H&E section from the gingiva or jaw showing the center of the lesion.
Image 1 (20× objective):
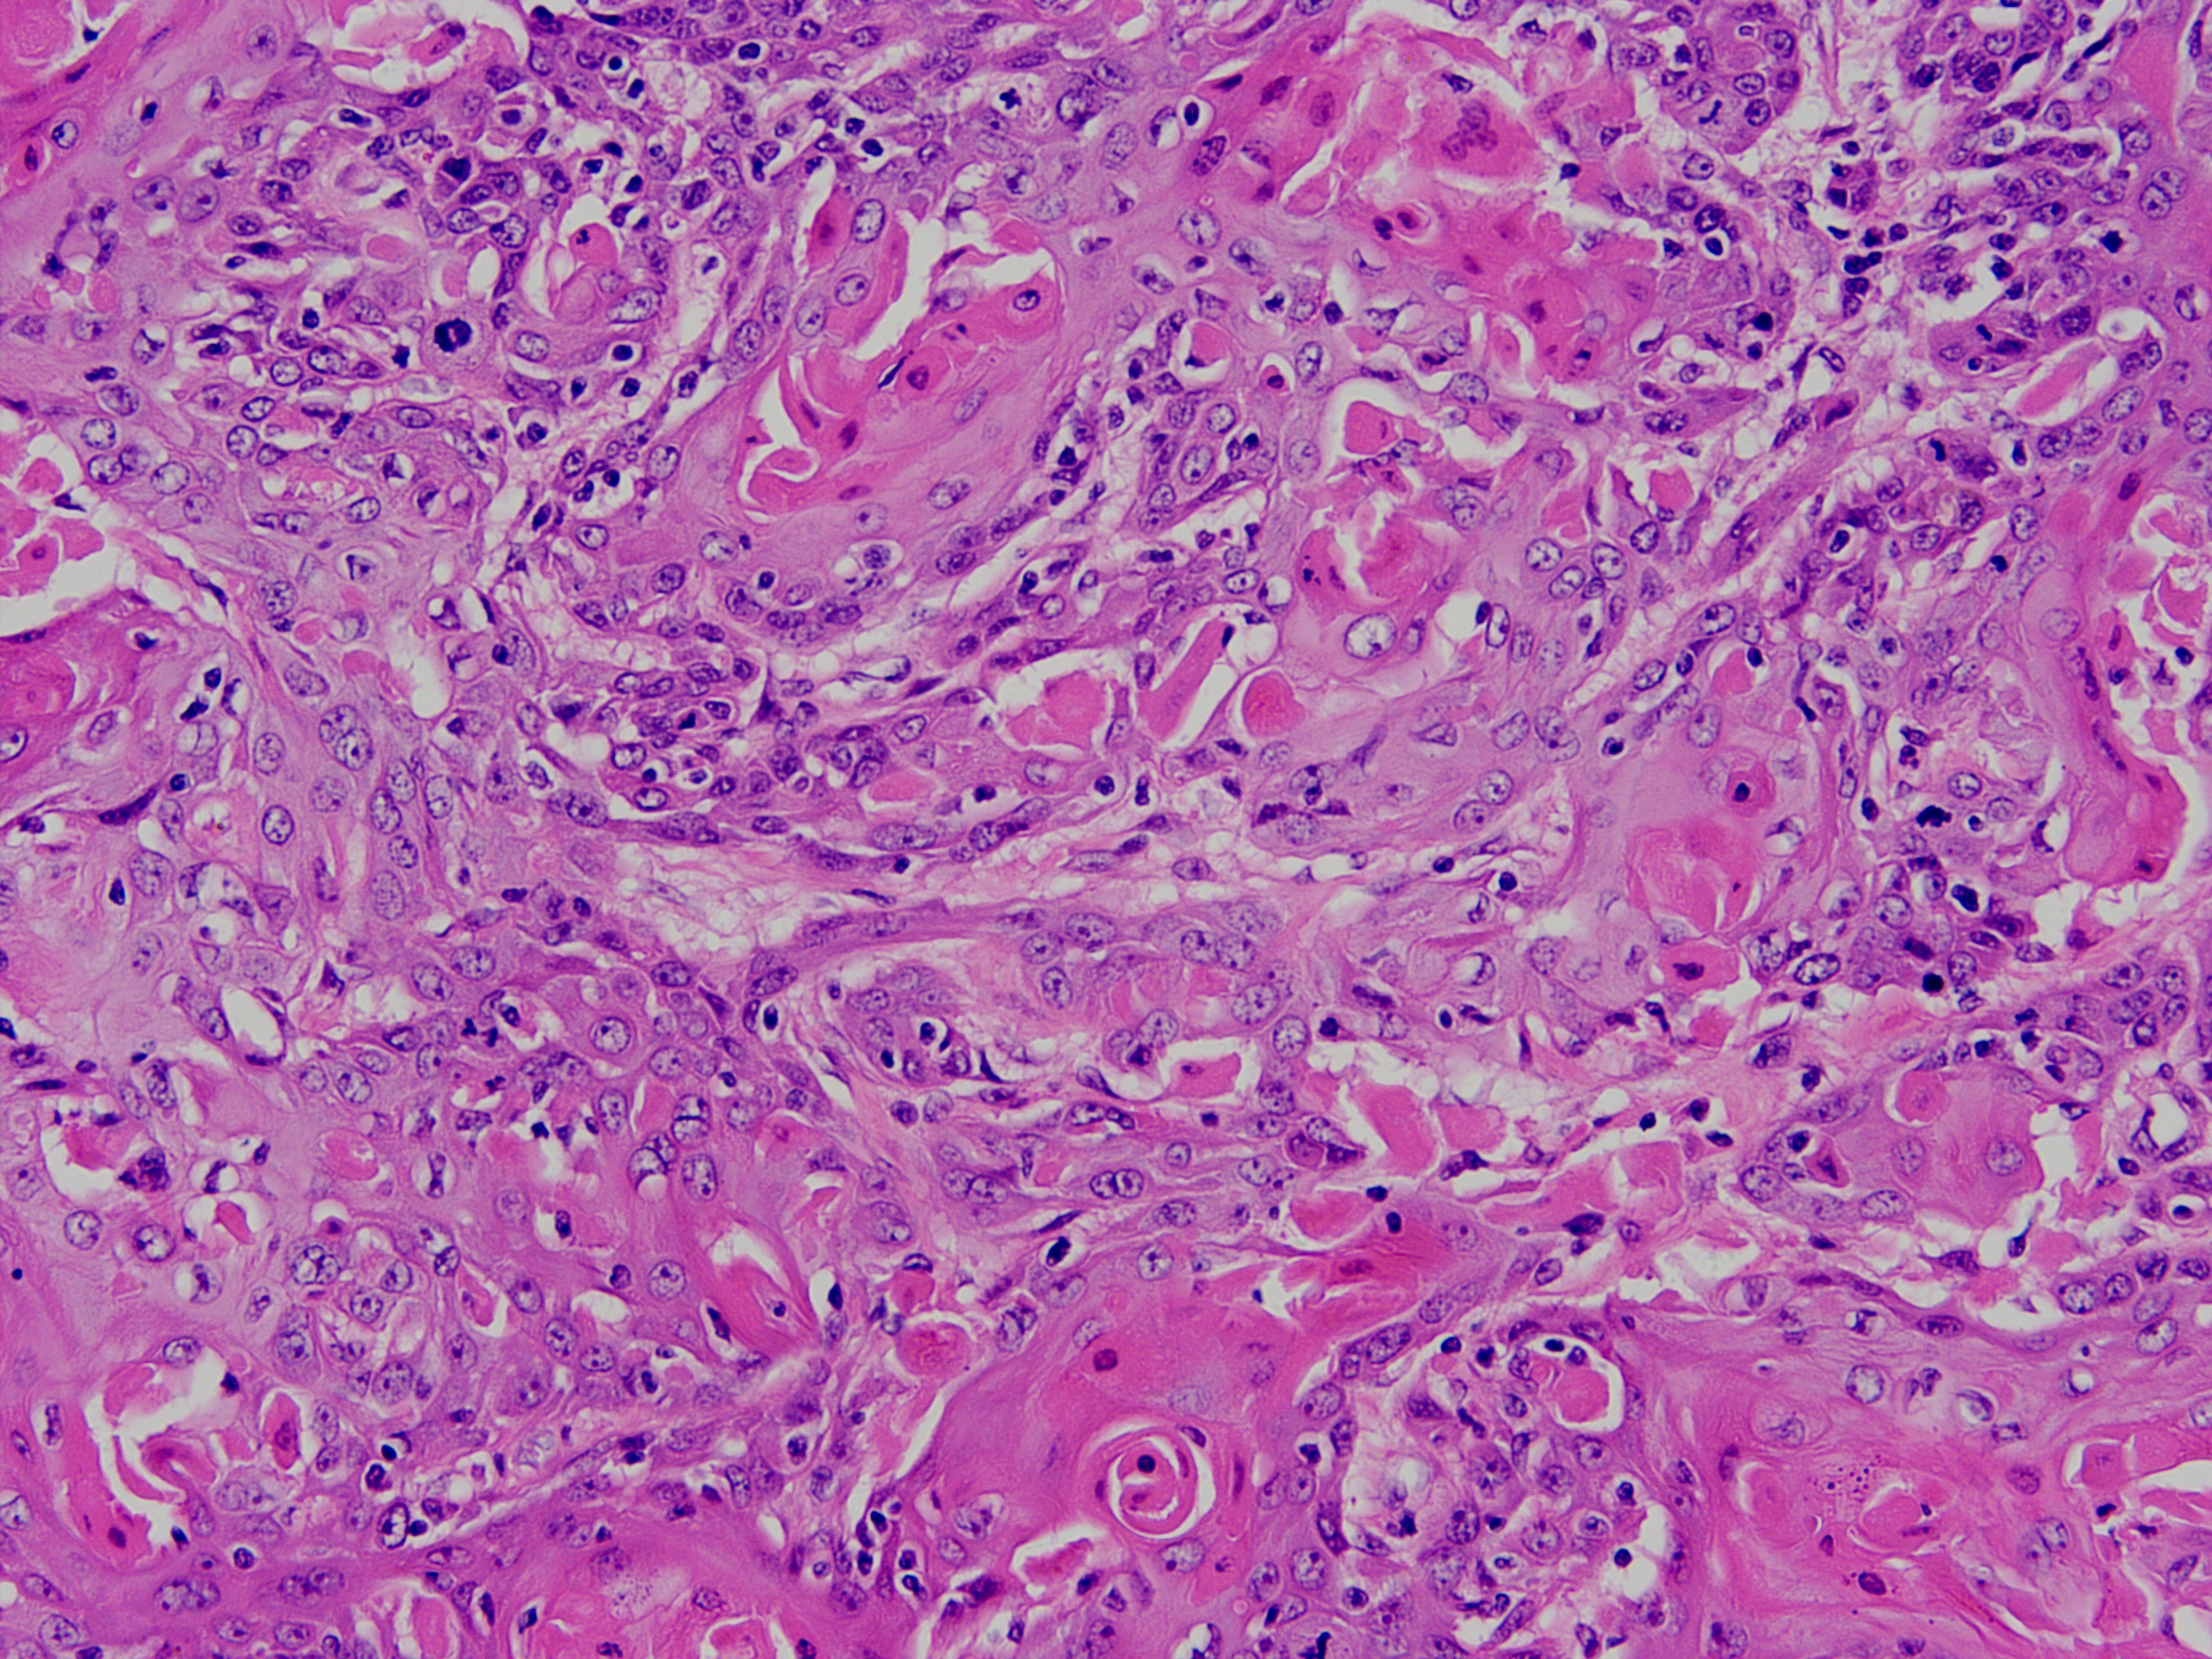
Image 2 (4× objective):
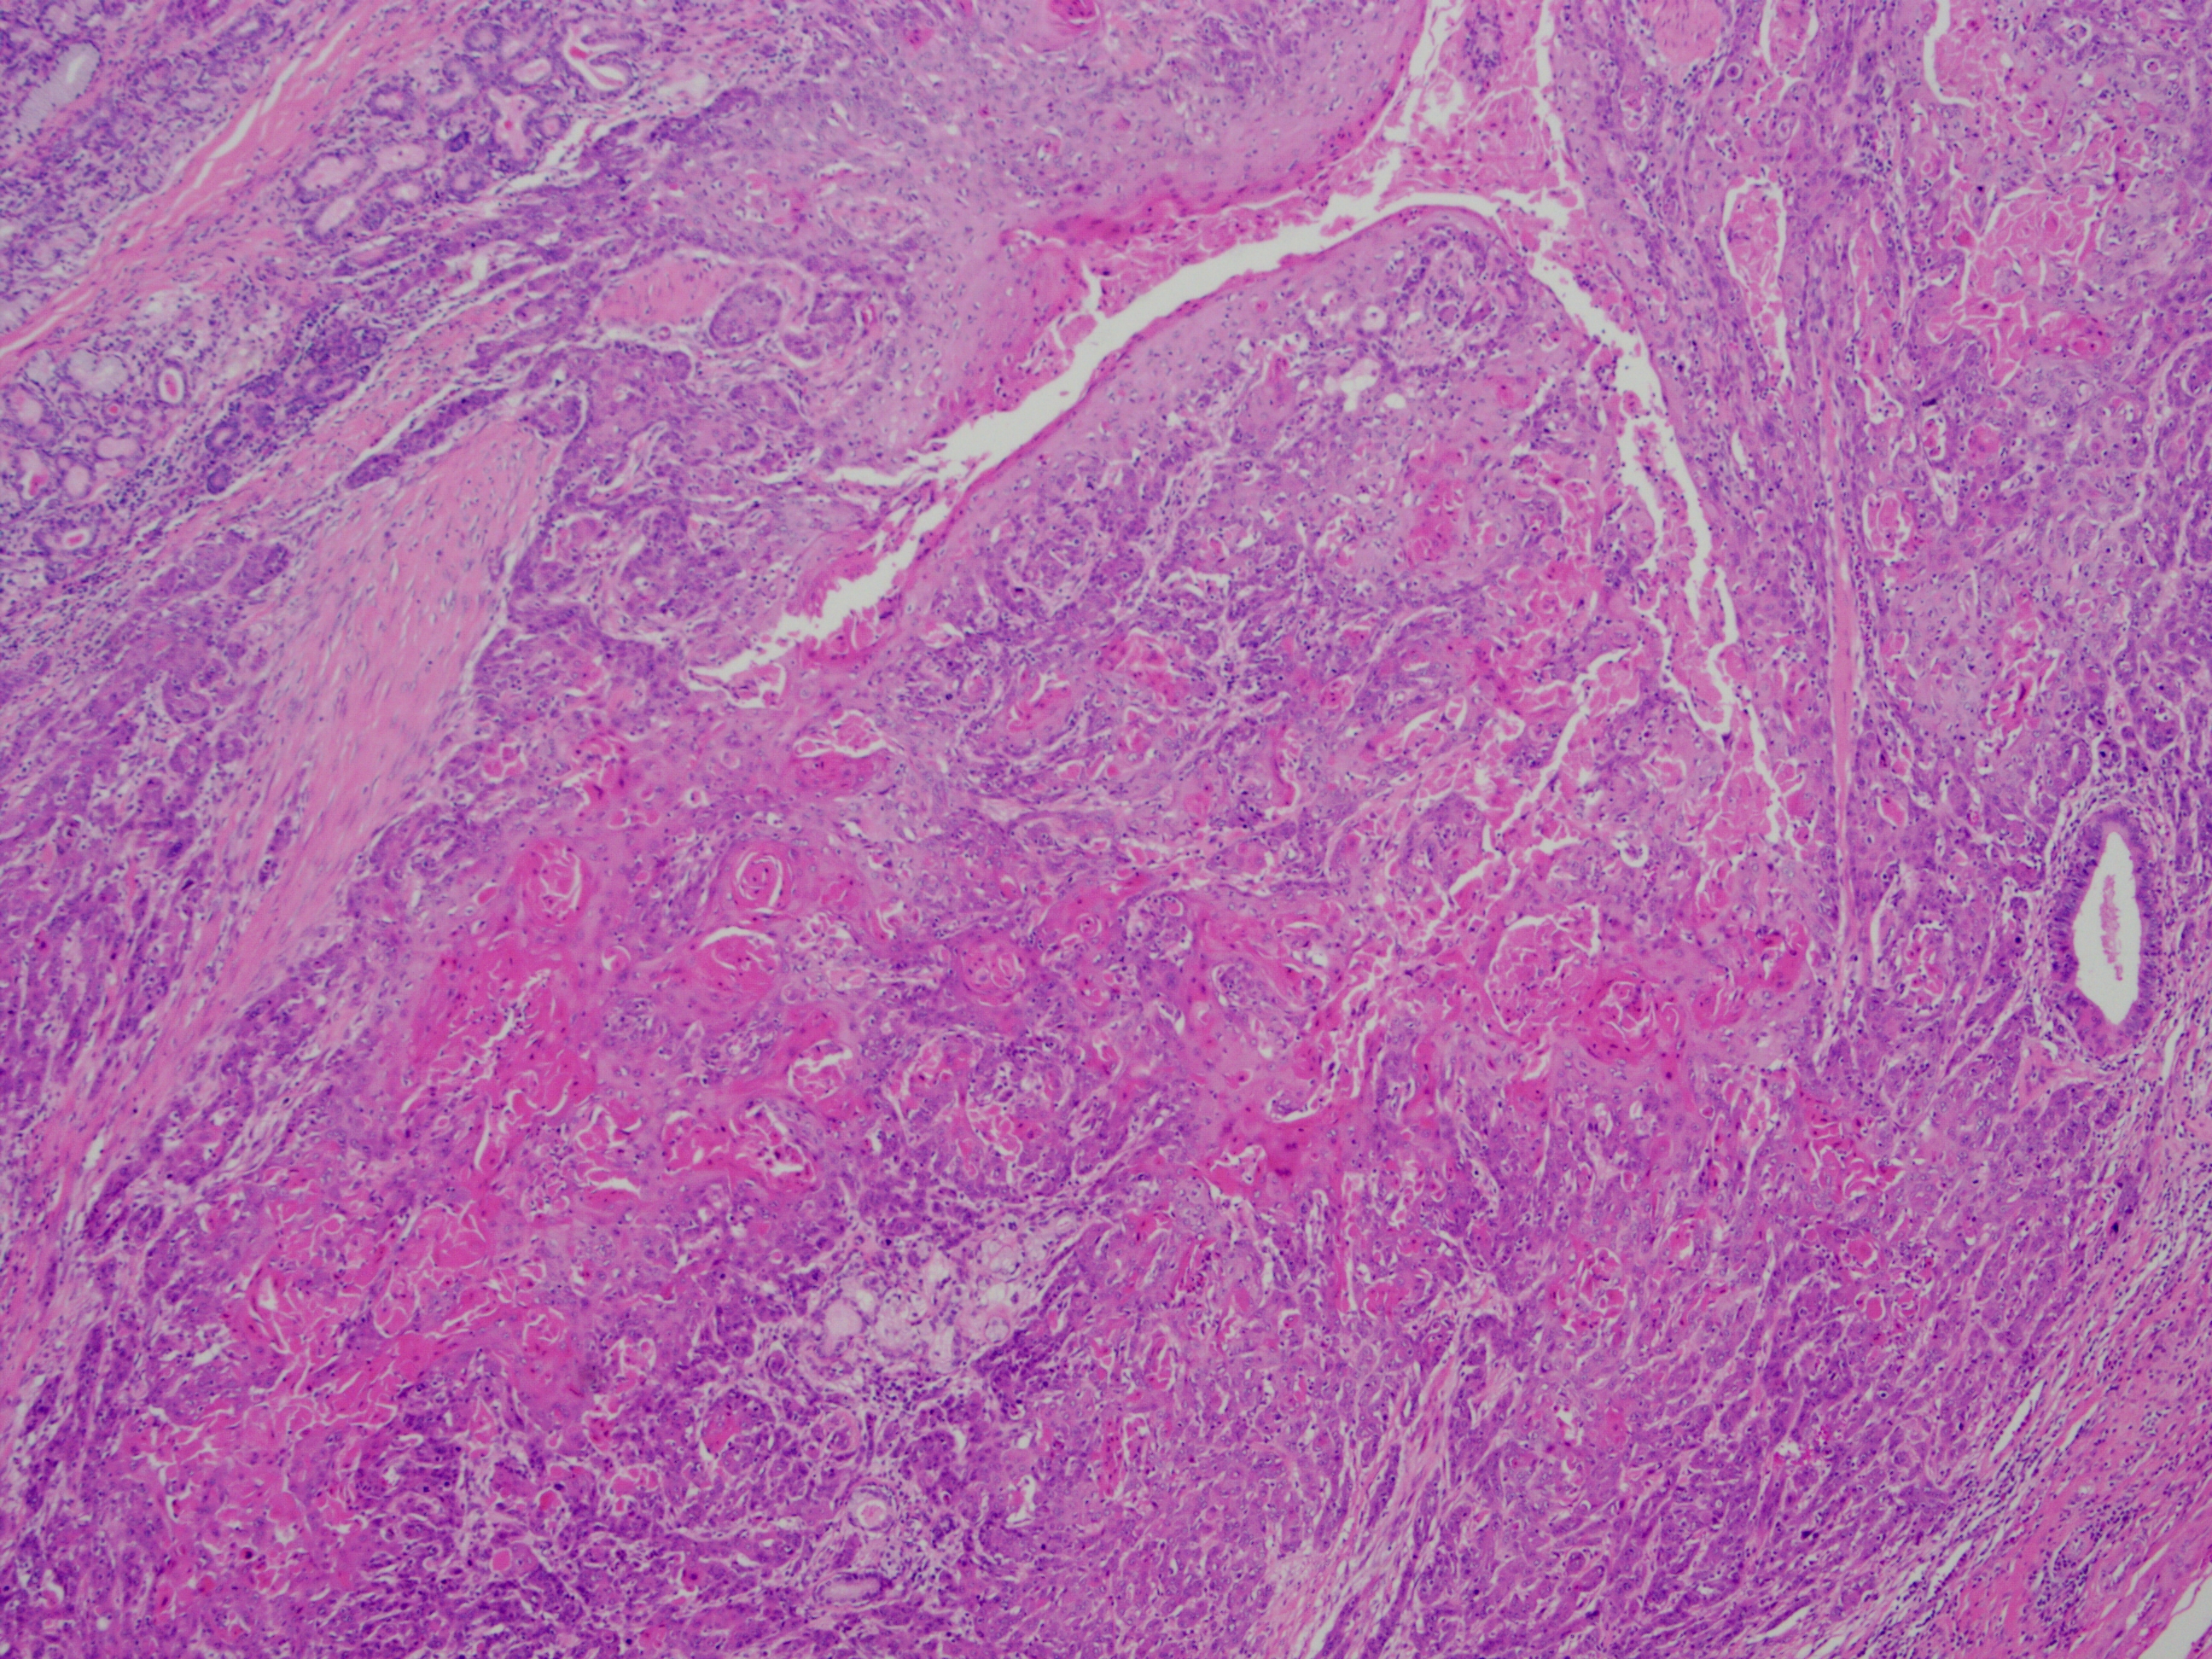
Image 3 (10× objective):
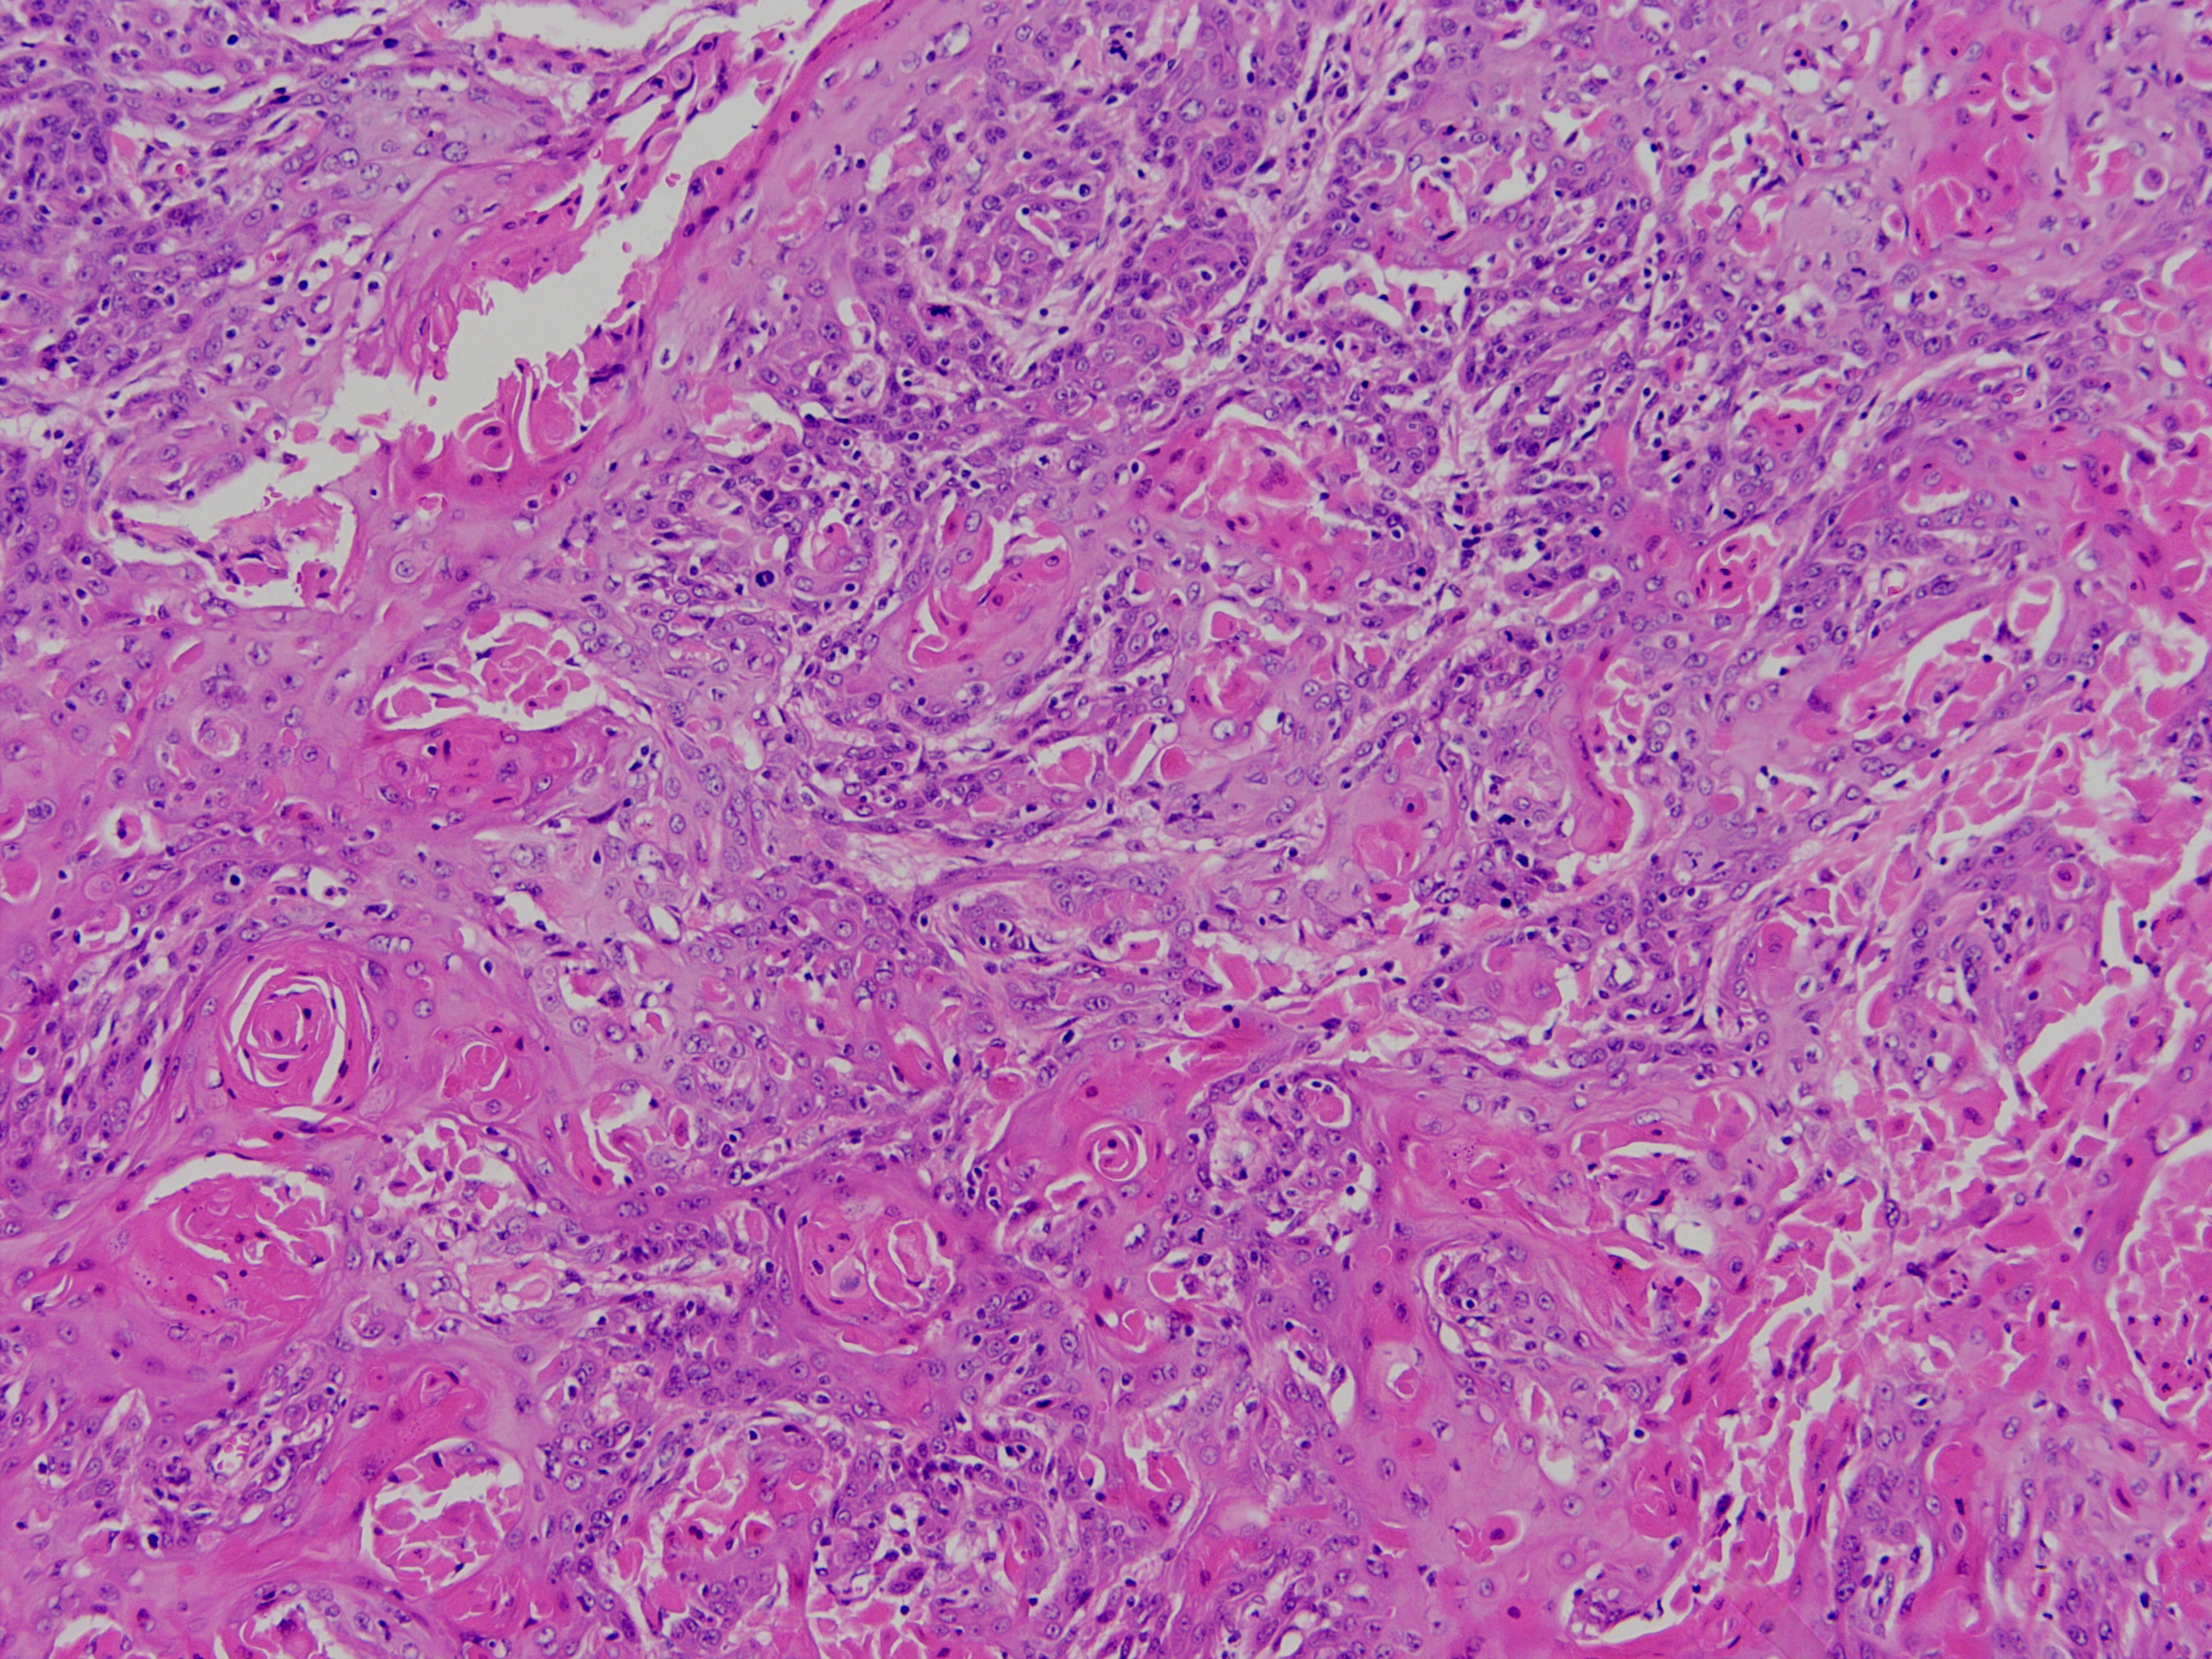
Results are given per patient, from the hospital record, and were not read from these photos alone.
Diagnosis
Moderately differentiated squamous cell carcinoma of the gingiva or jaw.
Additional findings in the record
The record also documents perineural invasion and metastasis to head and neck lymph nodes. The record does not list vascular invasion. The resection margin was negative.